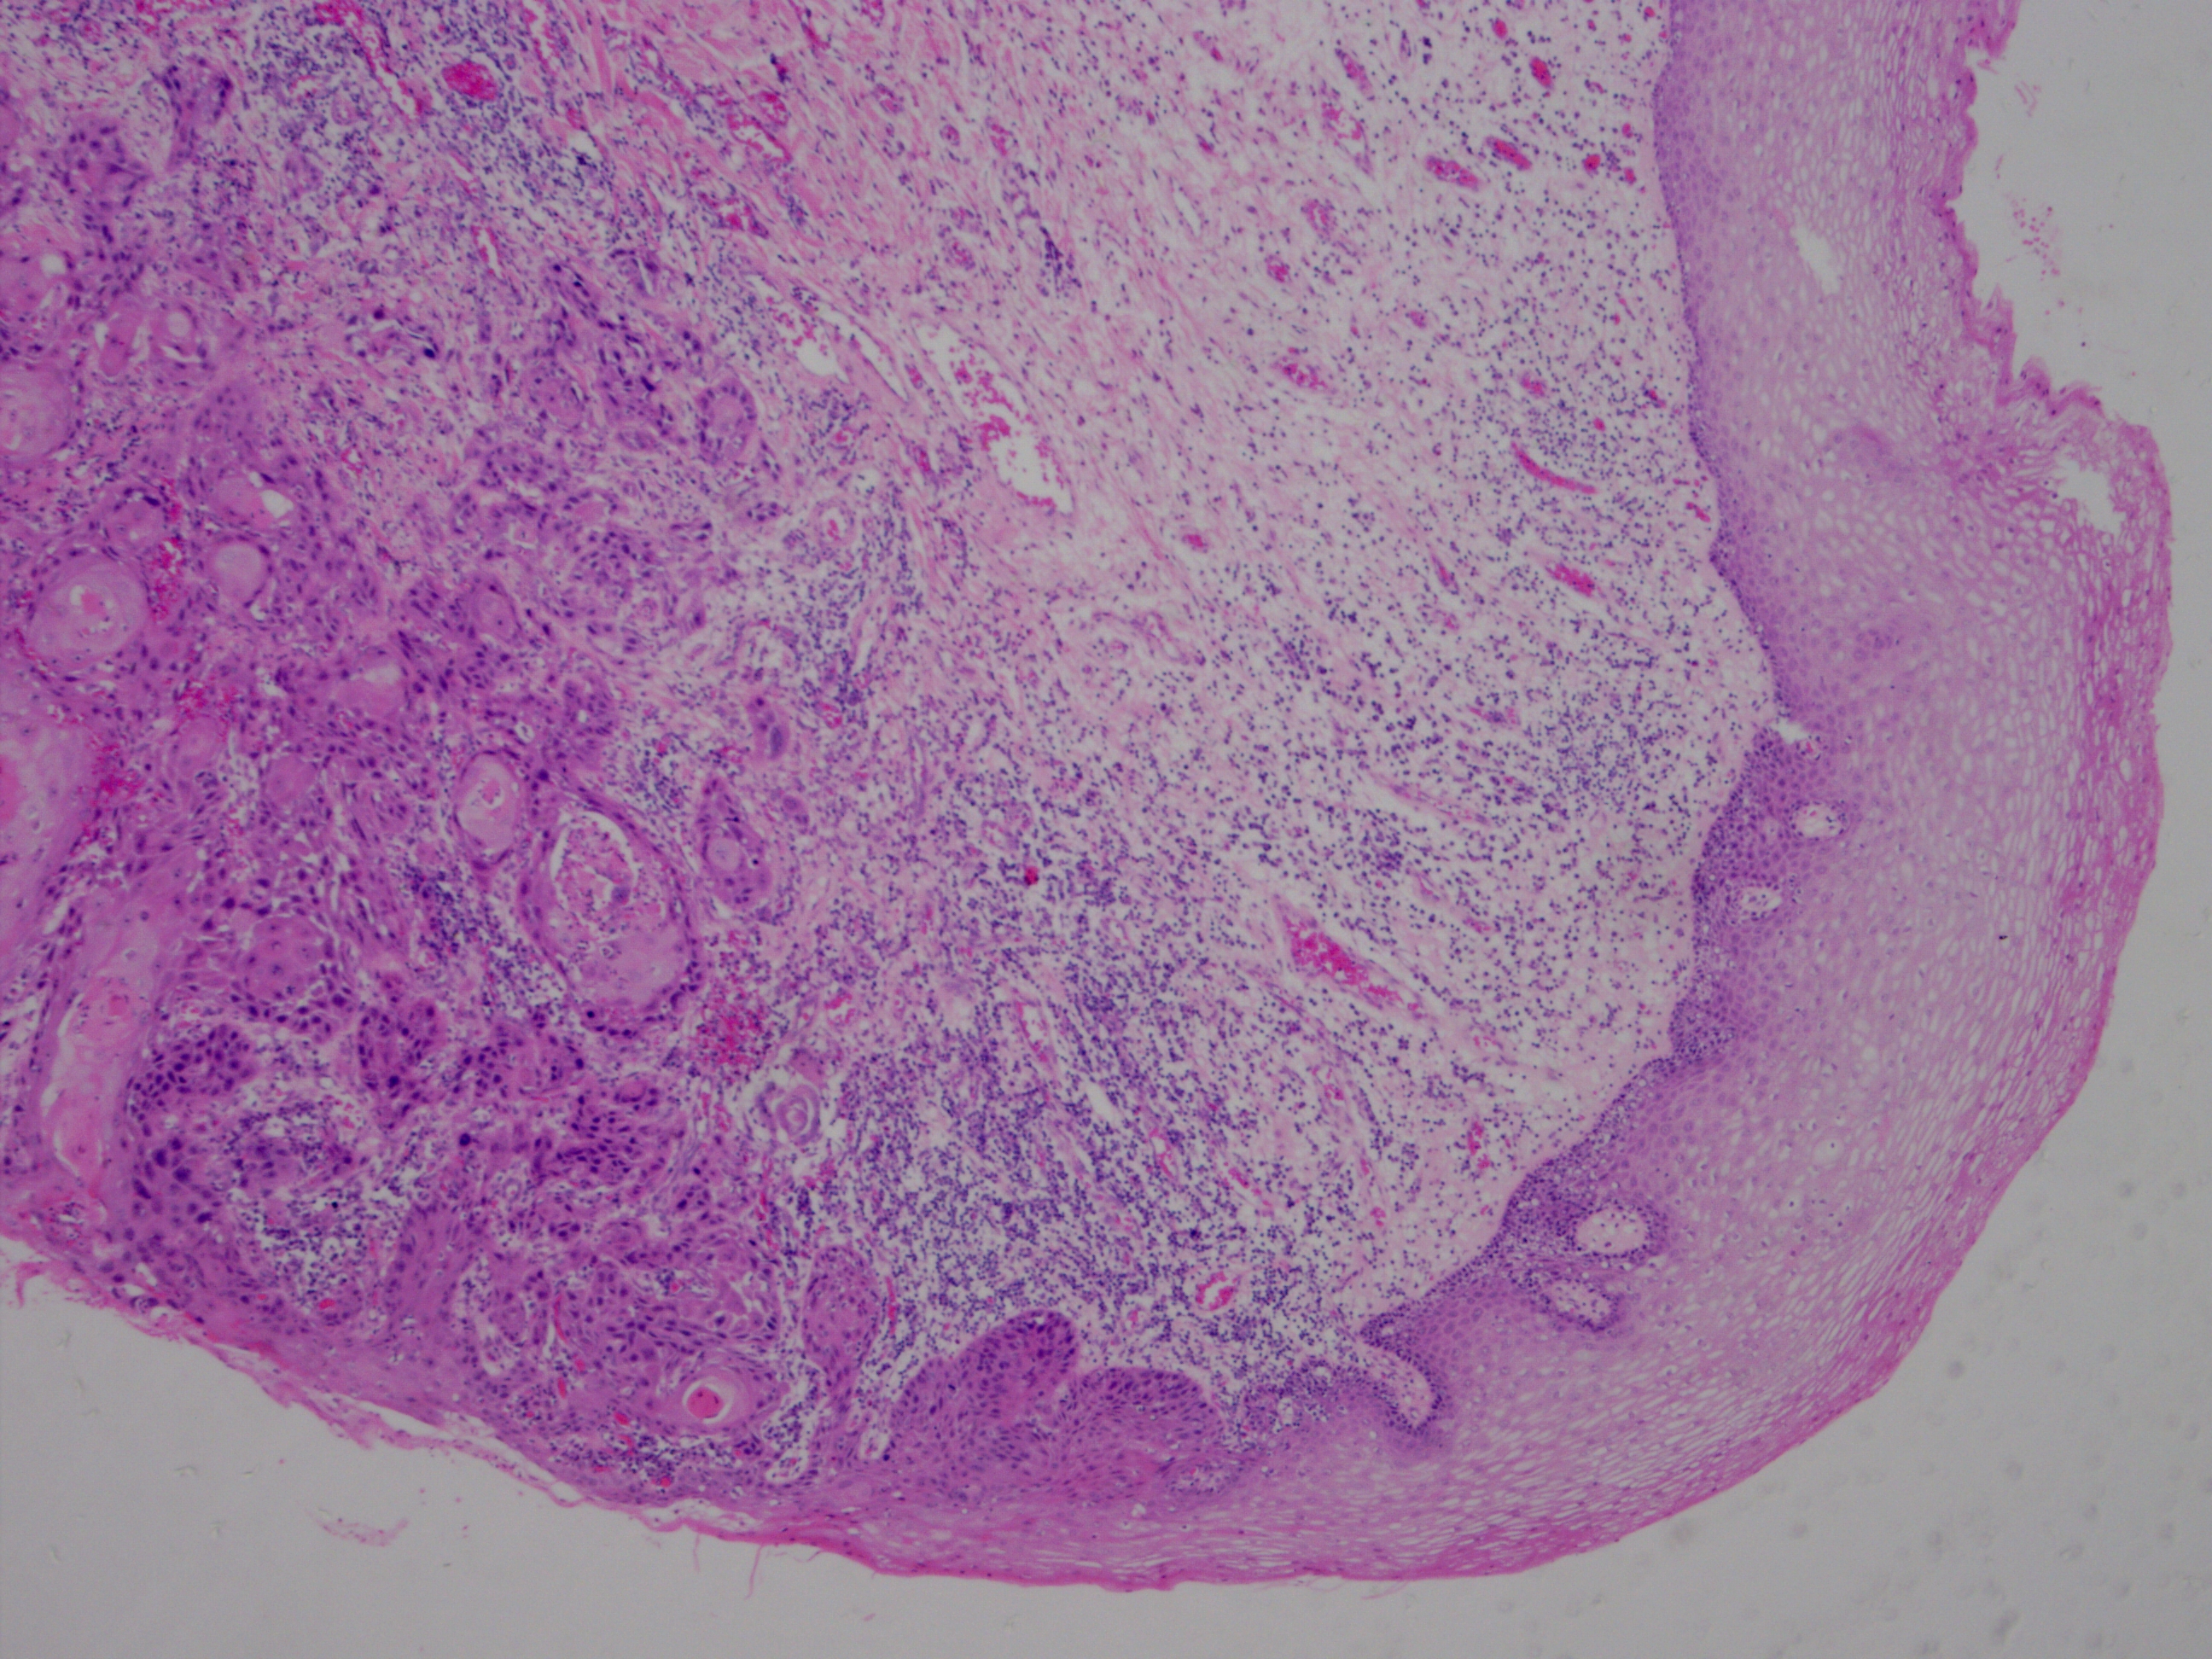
Figure 1. H&E, original magnification x40.
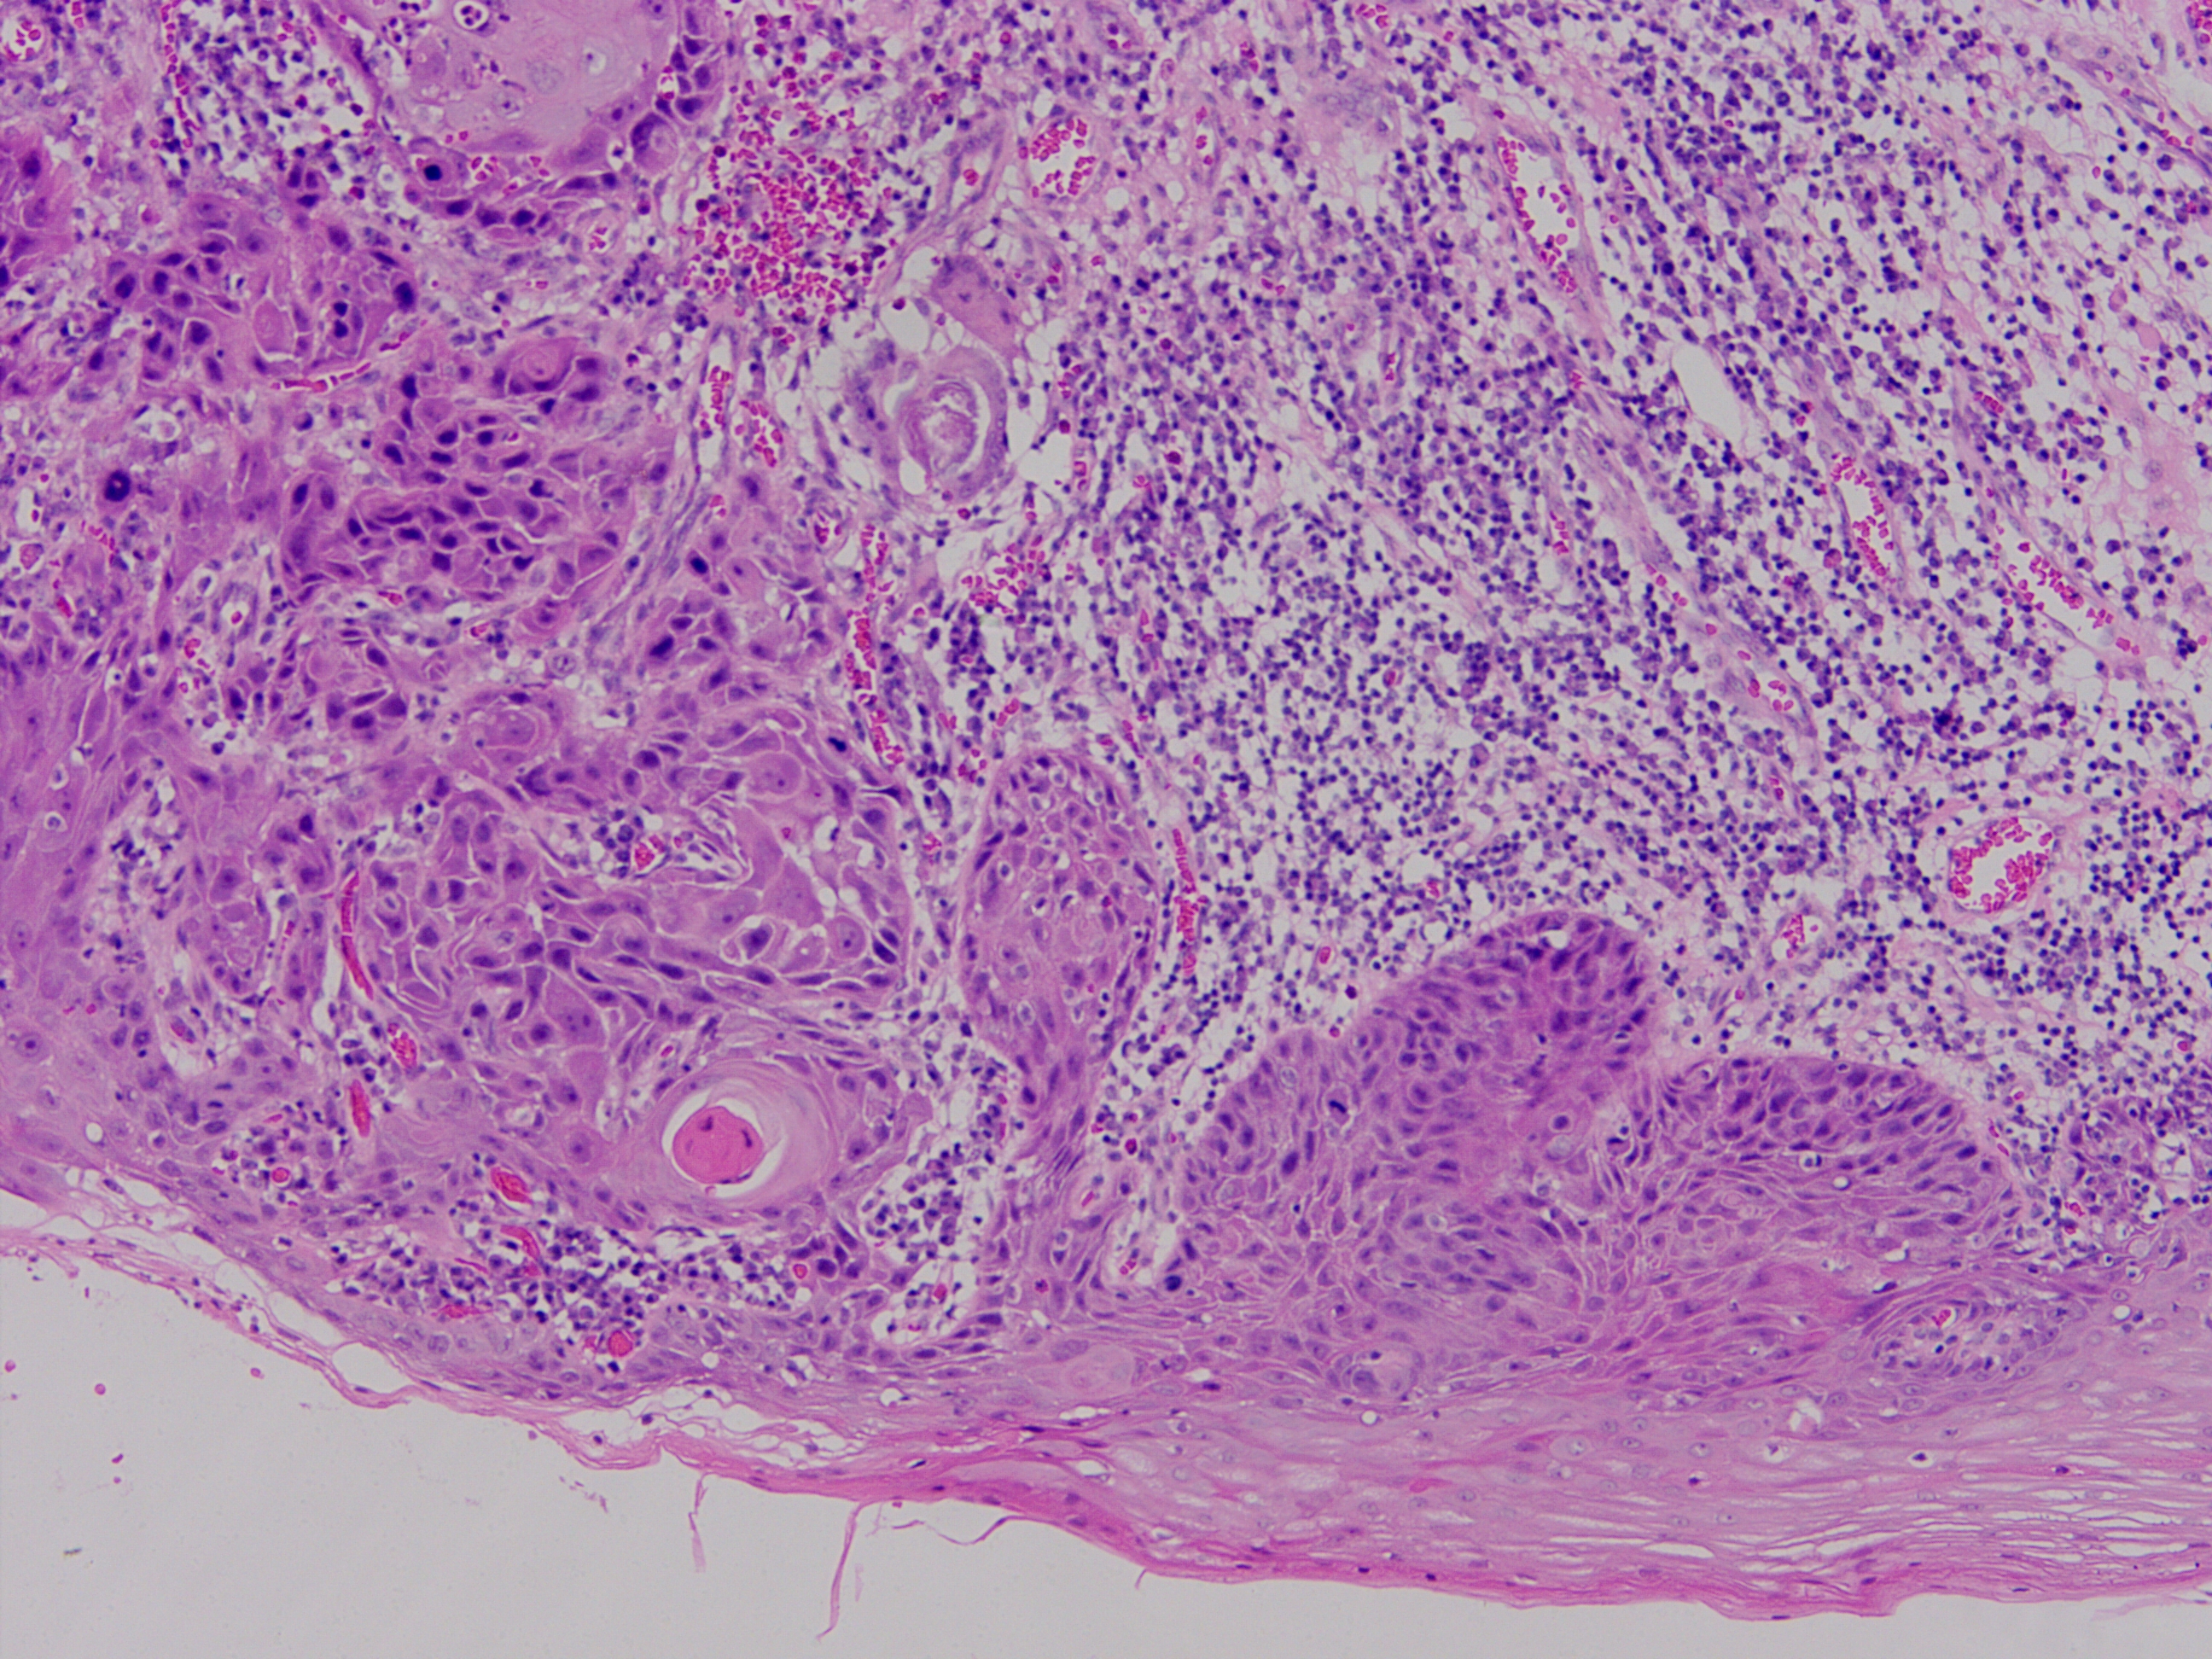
Figure 2. H&E, original magnification x100.
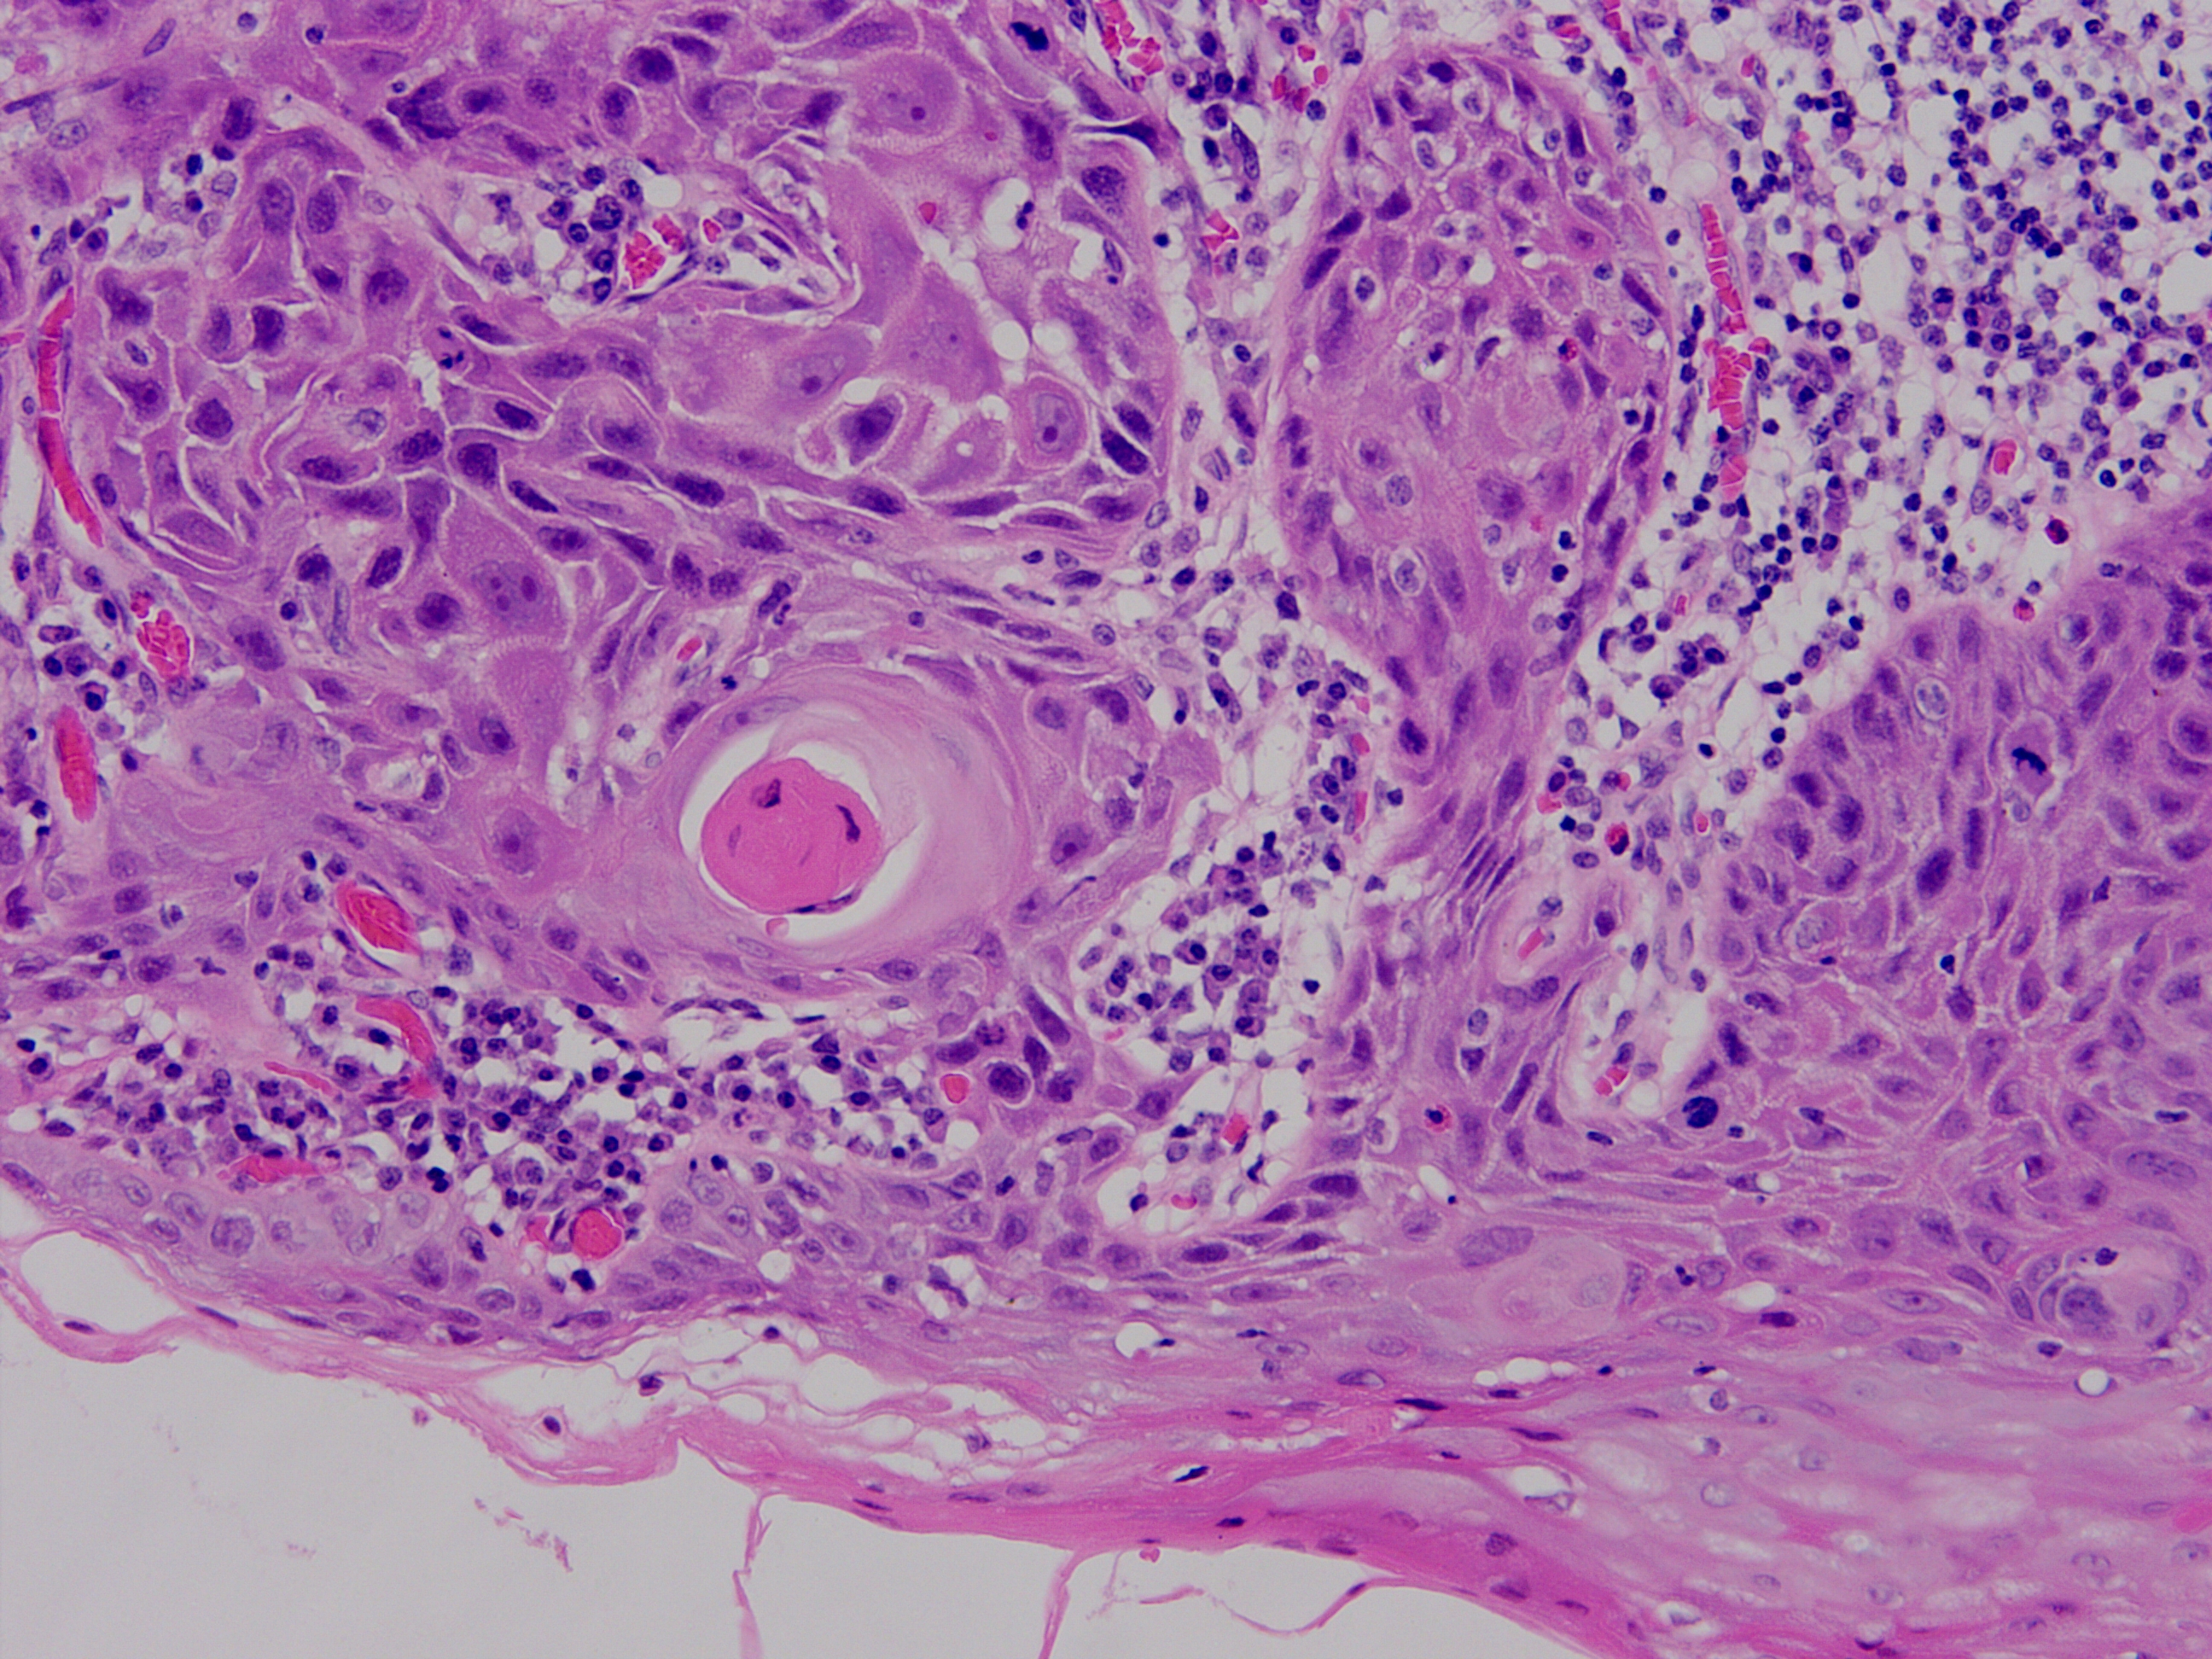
Figure 3. H&E, original magnification x200.
H&E-stained tissue from a patient who had surgery for a lesion of the inner cheek. The photos show the lesion.
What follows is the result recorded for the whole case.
Diagnosis: oral squamous cell carcinoma
Tumor differentiation: well differentiated